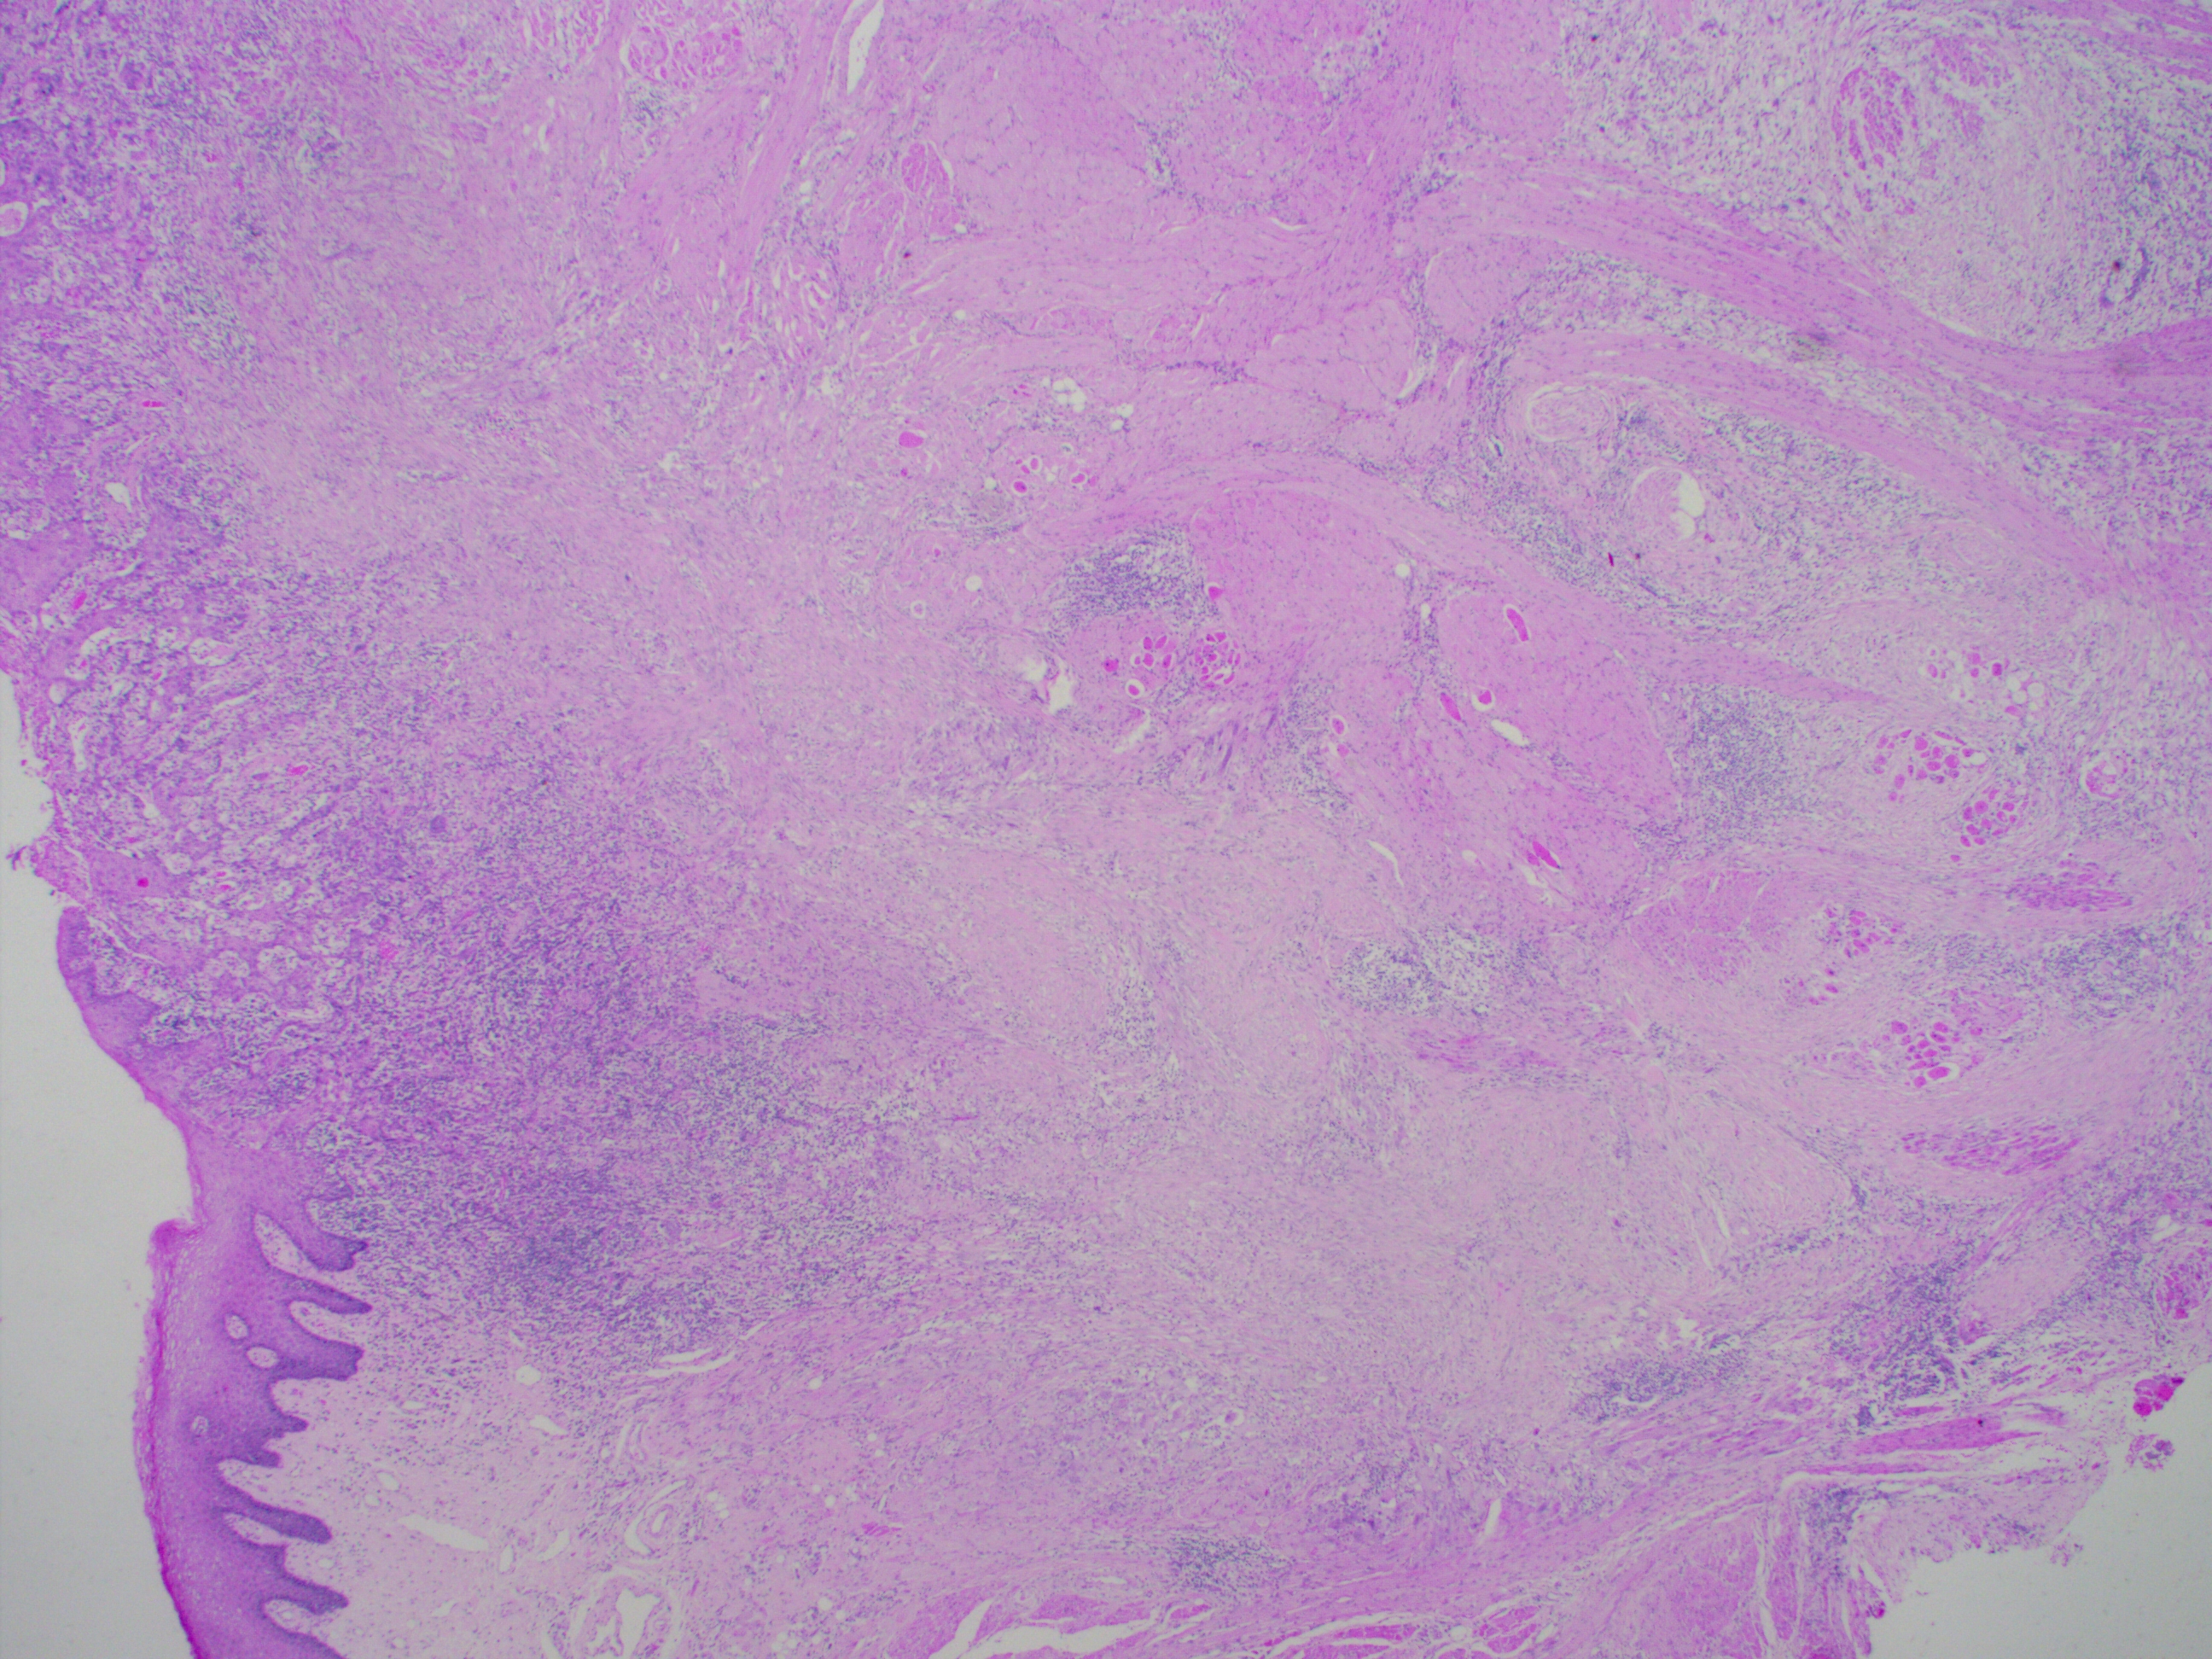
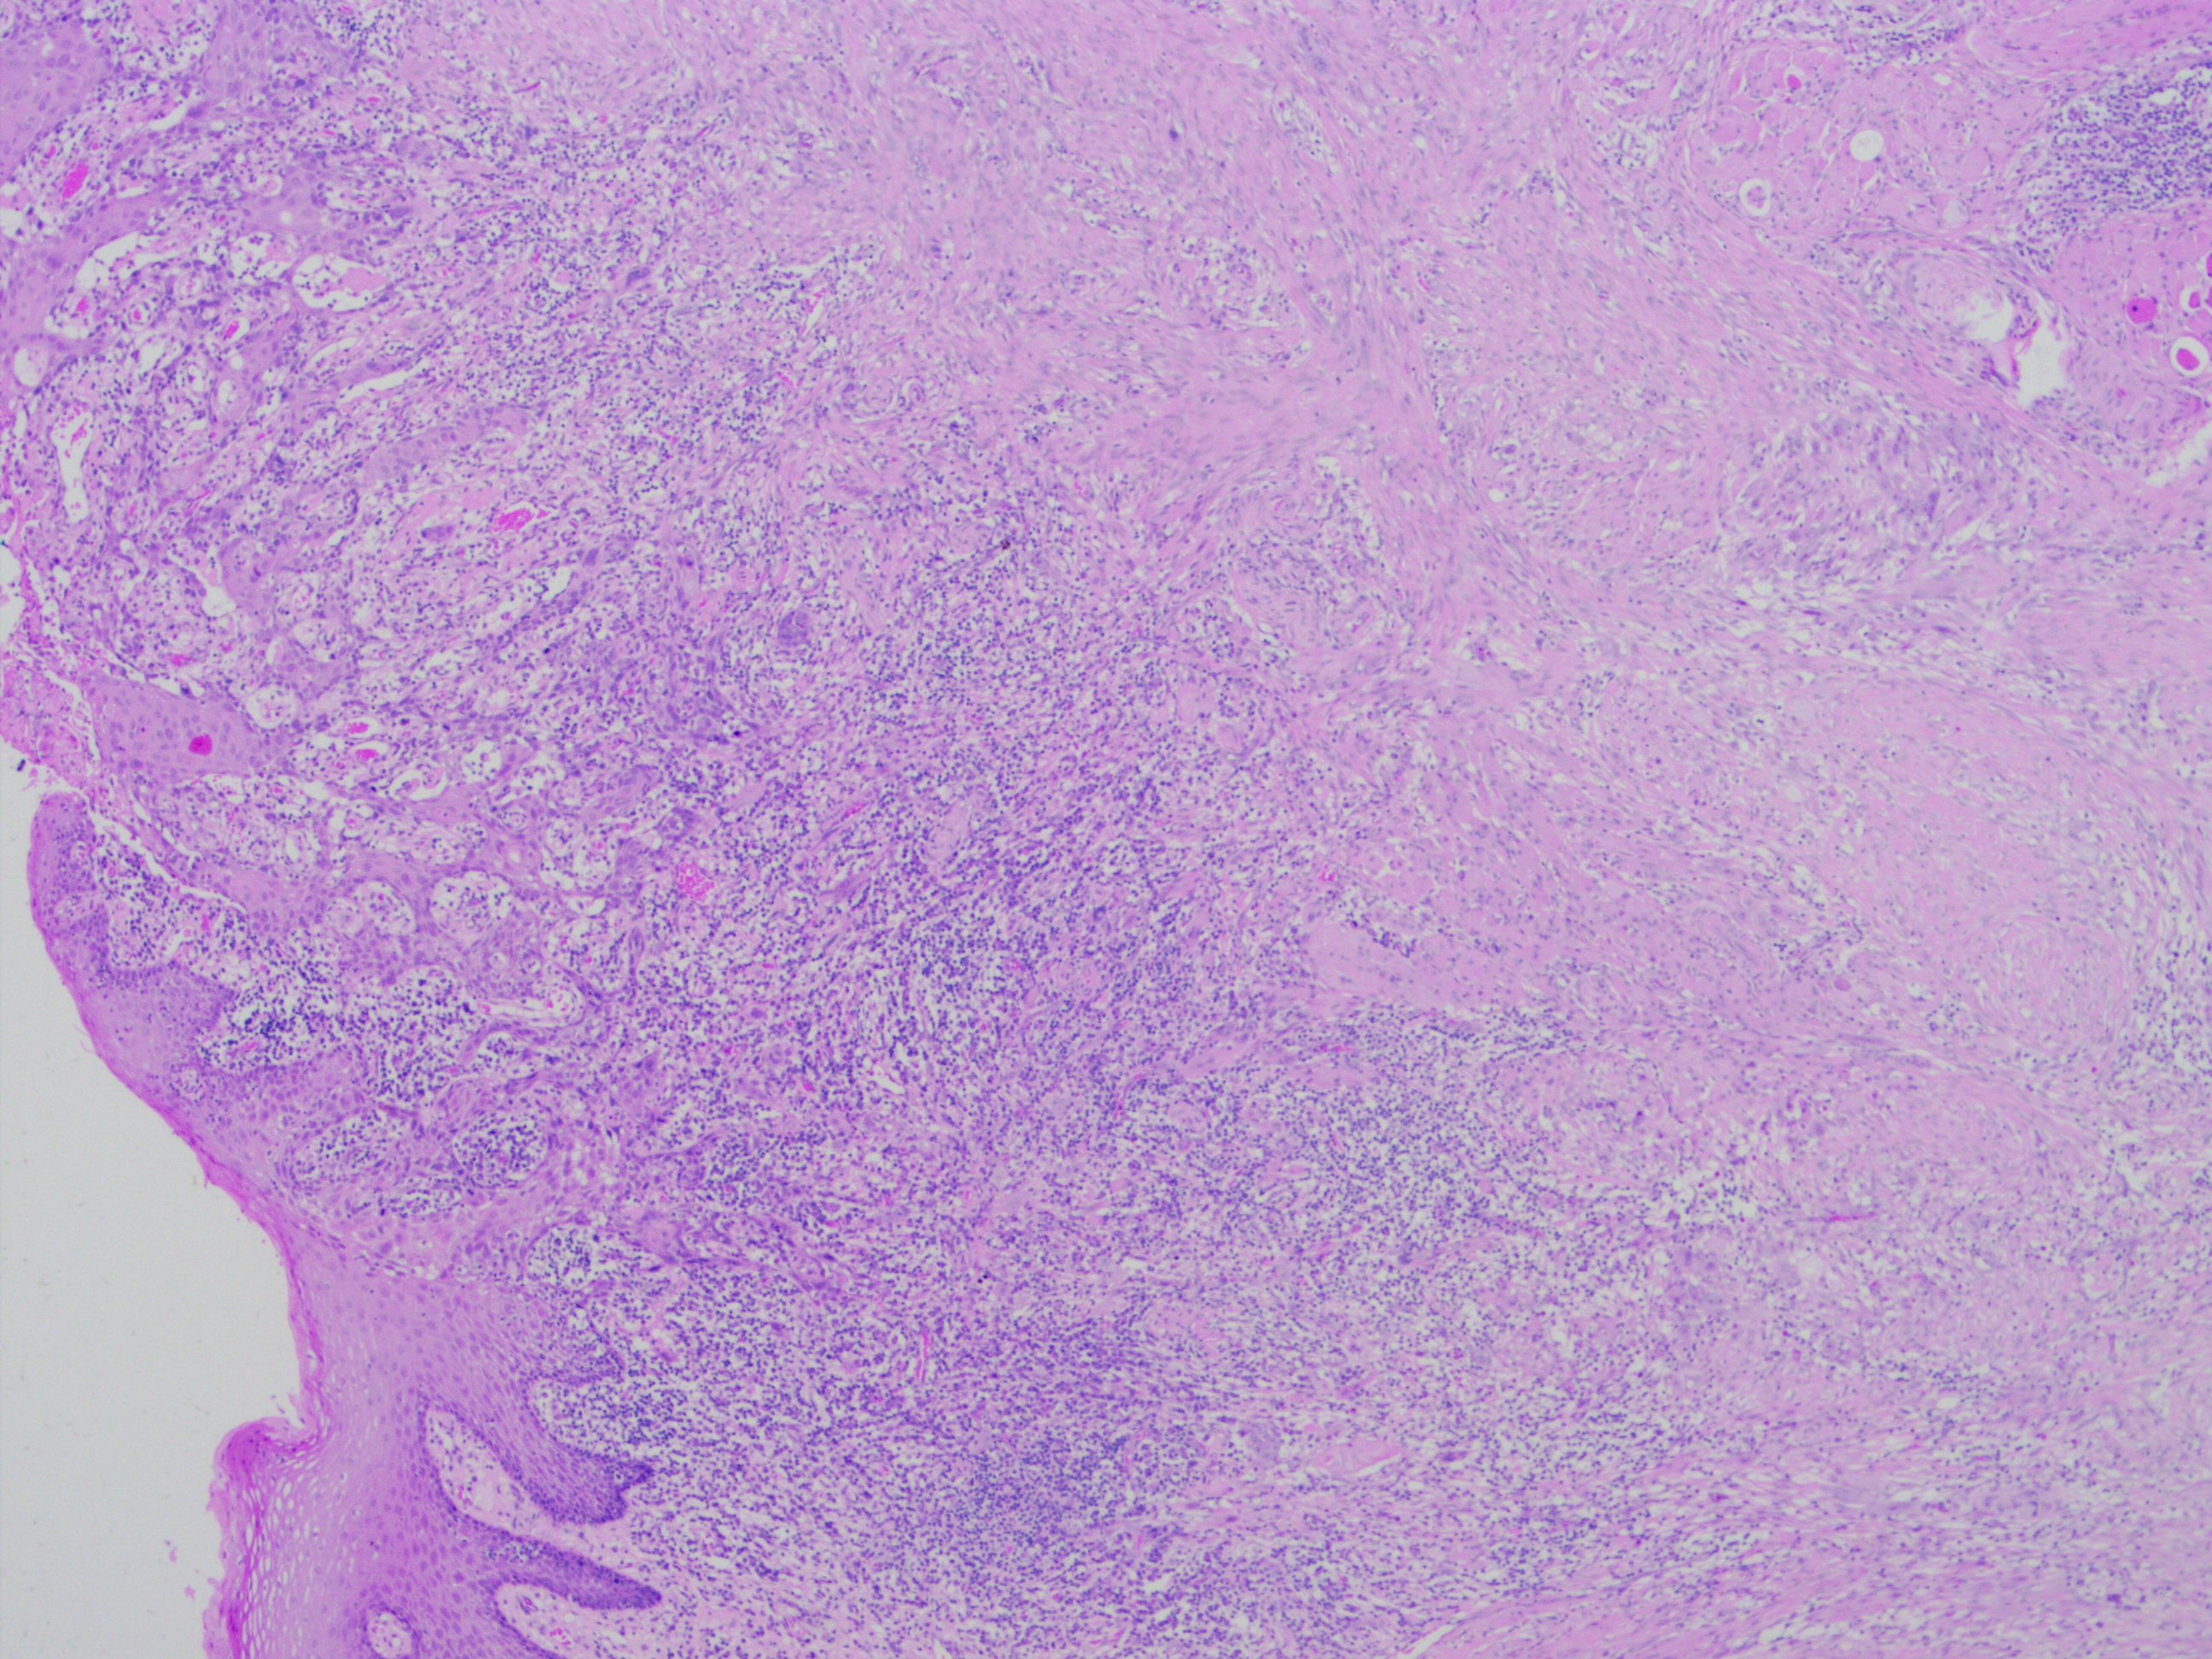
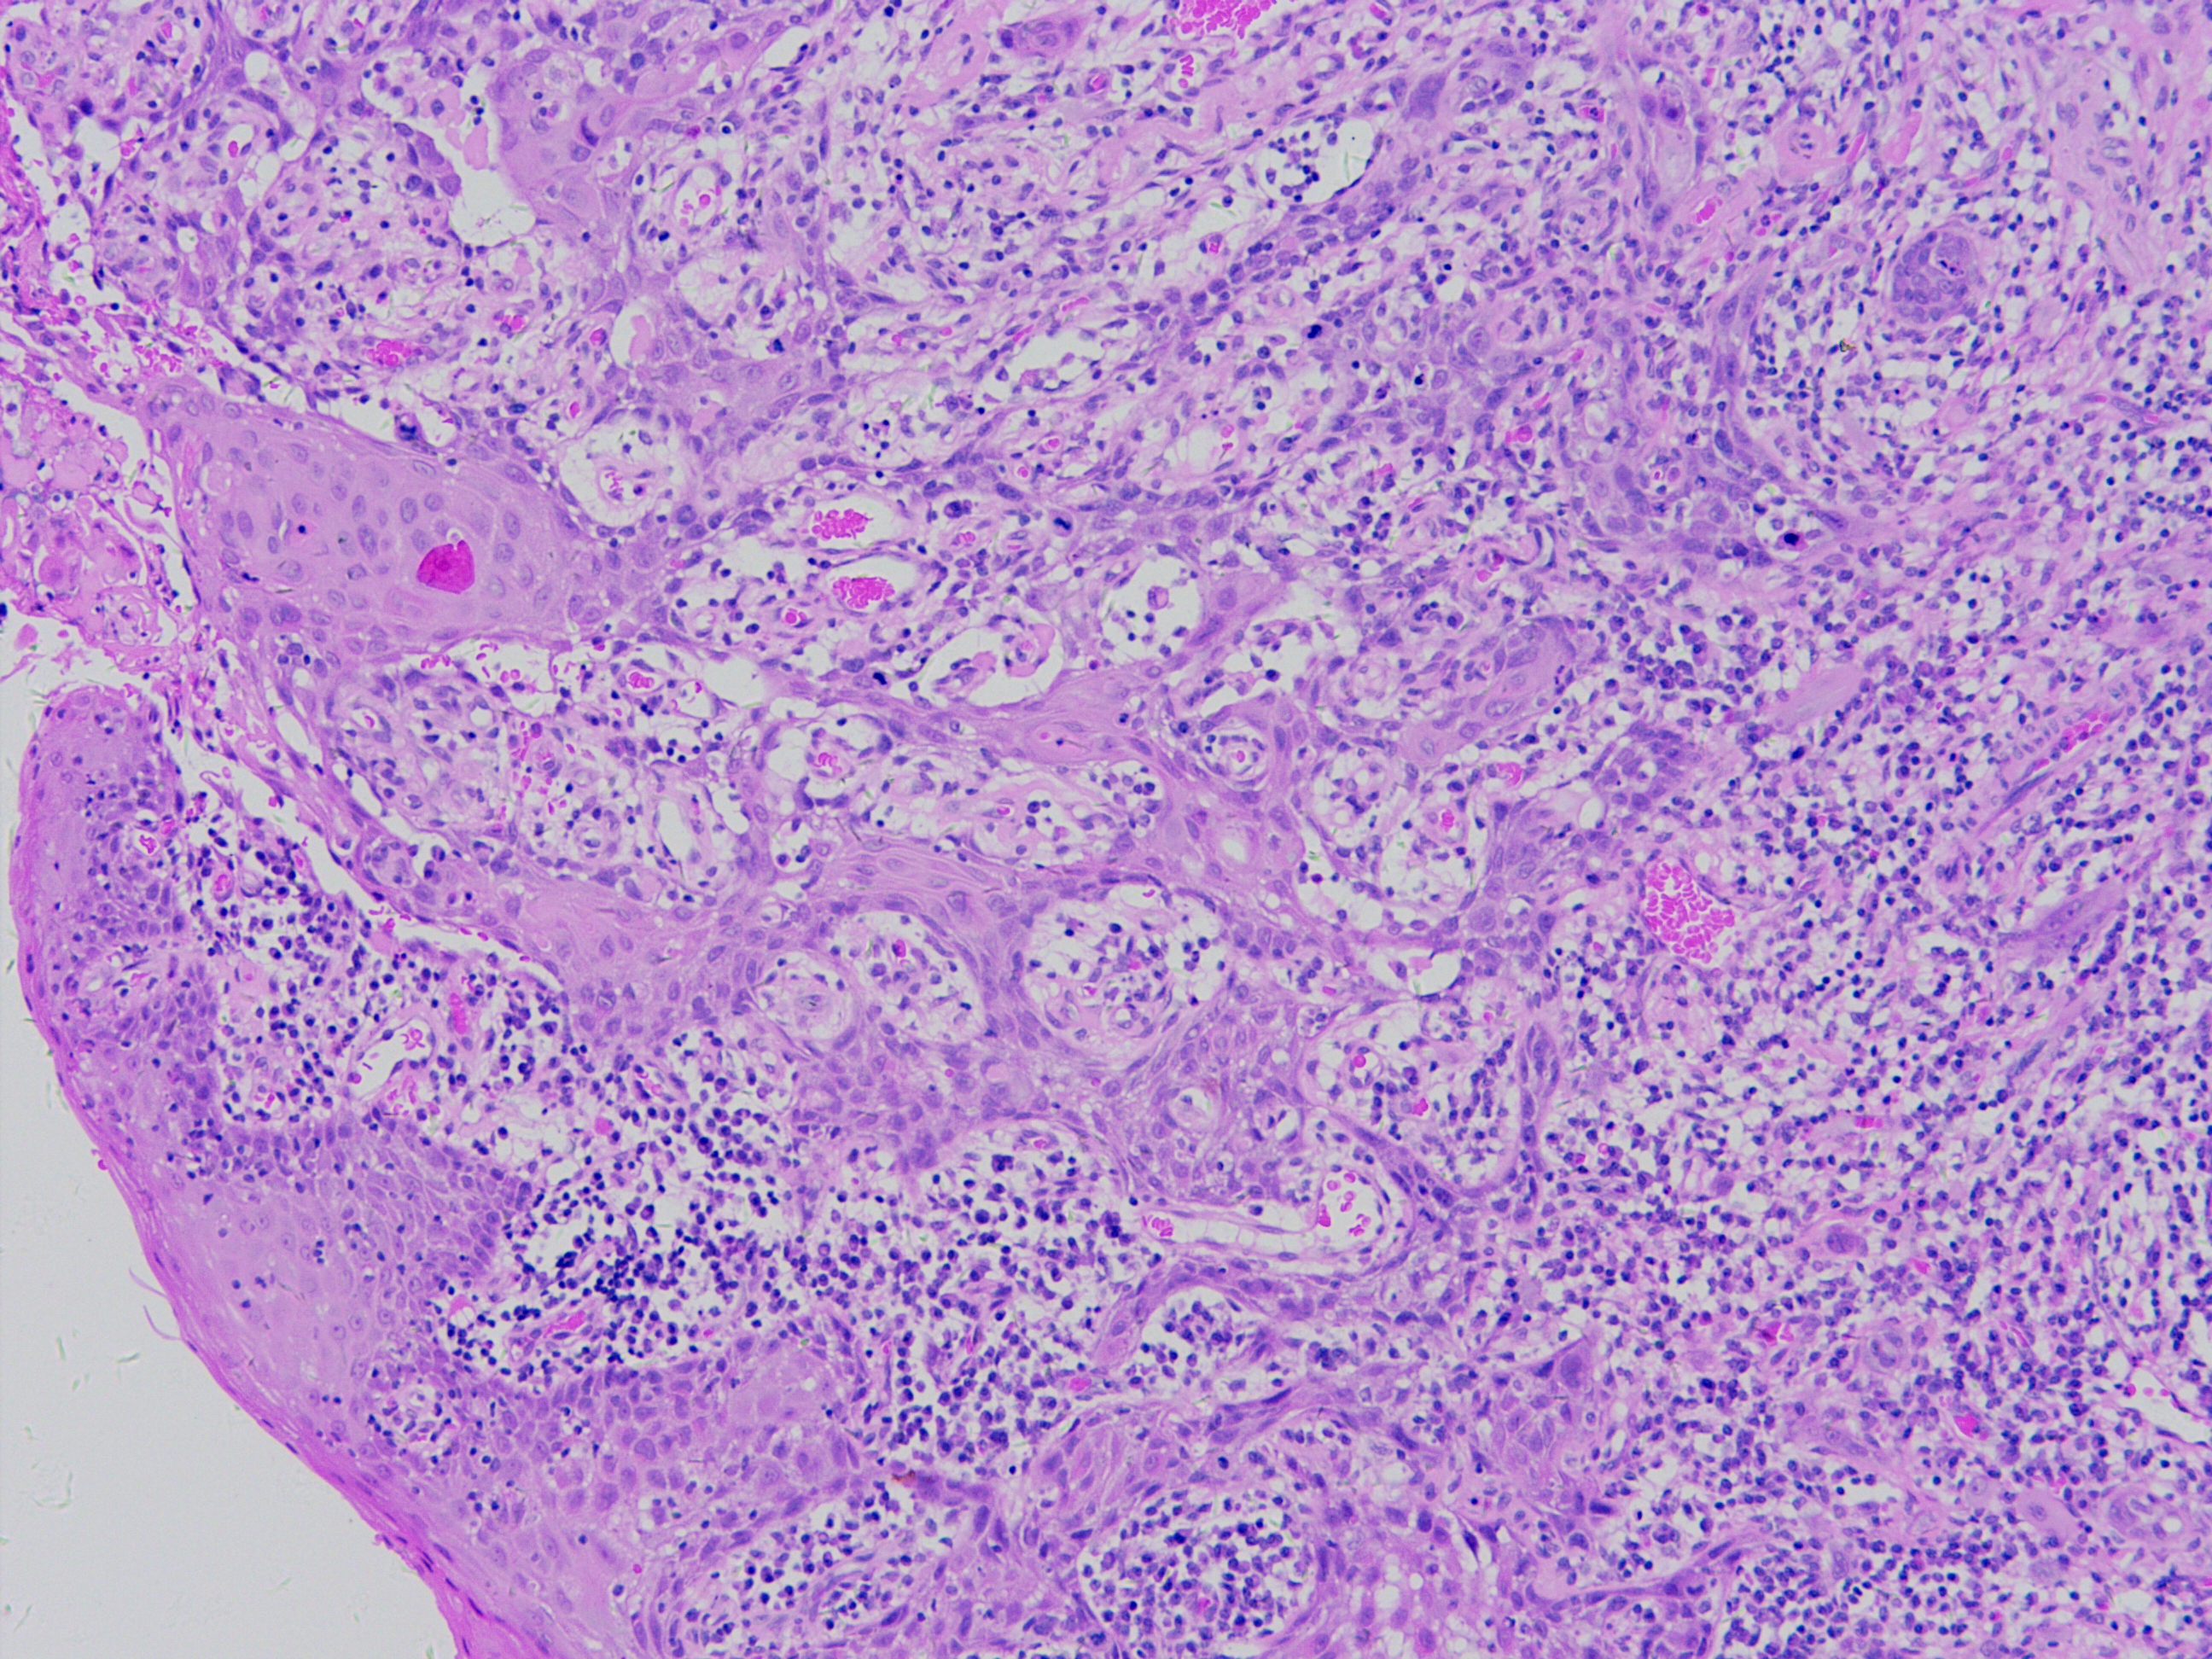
Paraffin section from the tongue, H&E: three microscope photos from the lesion at ×20, ×40 and ×100, in that order.
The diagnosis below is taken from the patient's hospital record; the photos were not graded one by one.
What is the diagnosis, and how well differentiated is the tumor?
Oral squamous cell carcinoma, moderately differentiated.